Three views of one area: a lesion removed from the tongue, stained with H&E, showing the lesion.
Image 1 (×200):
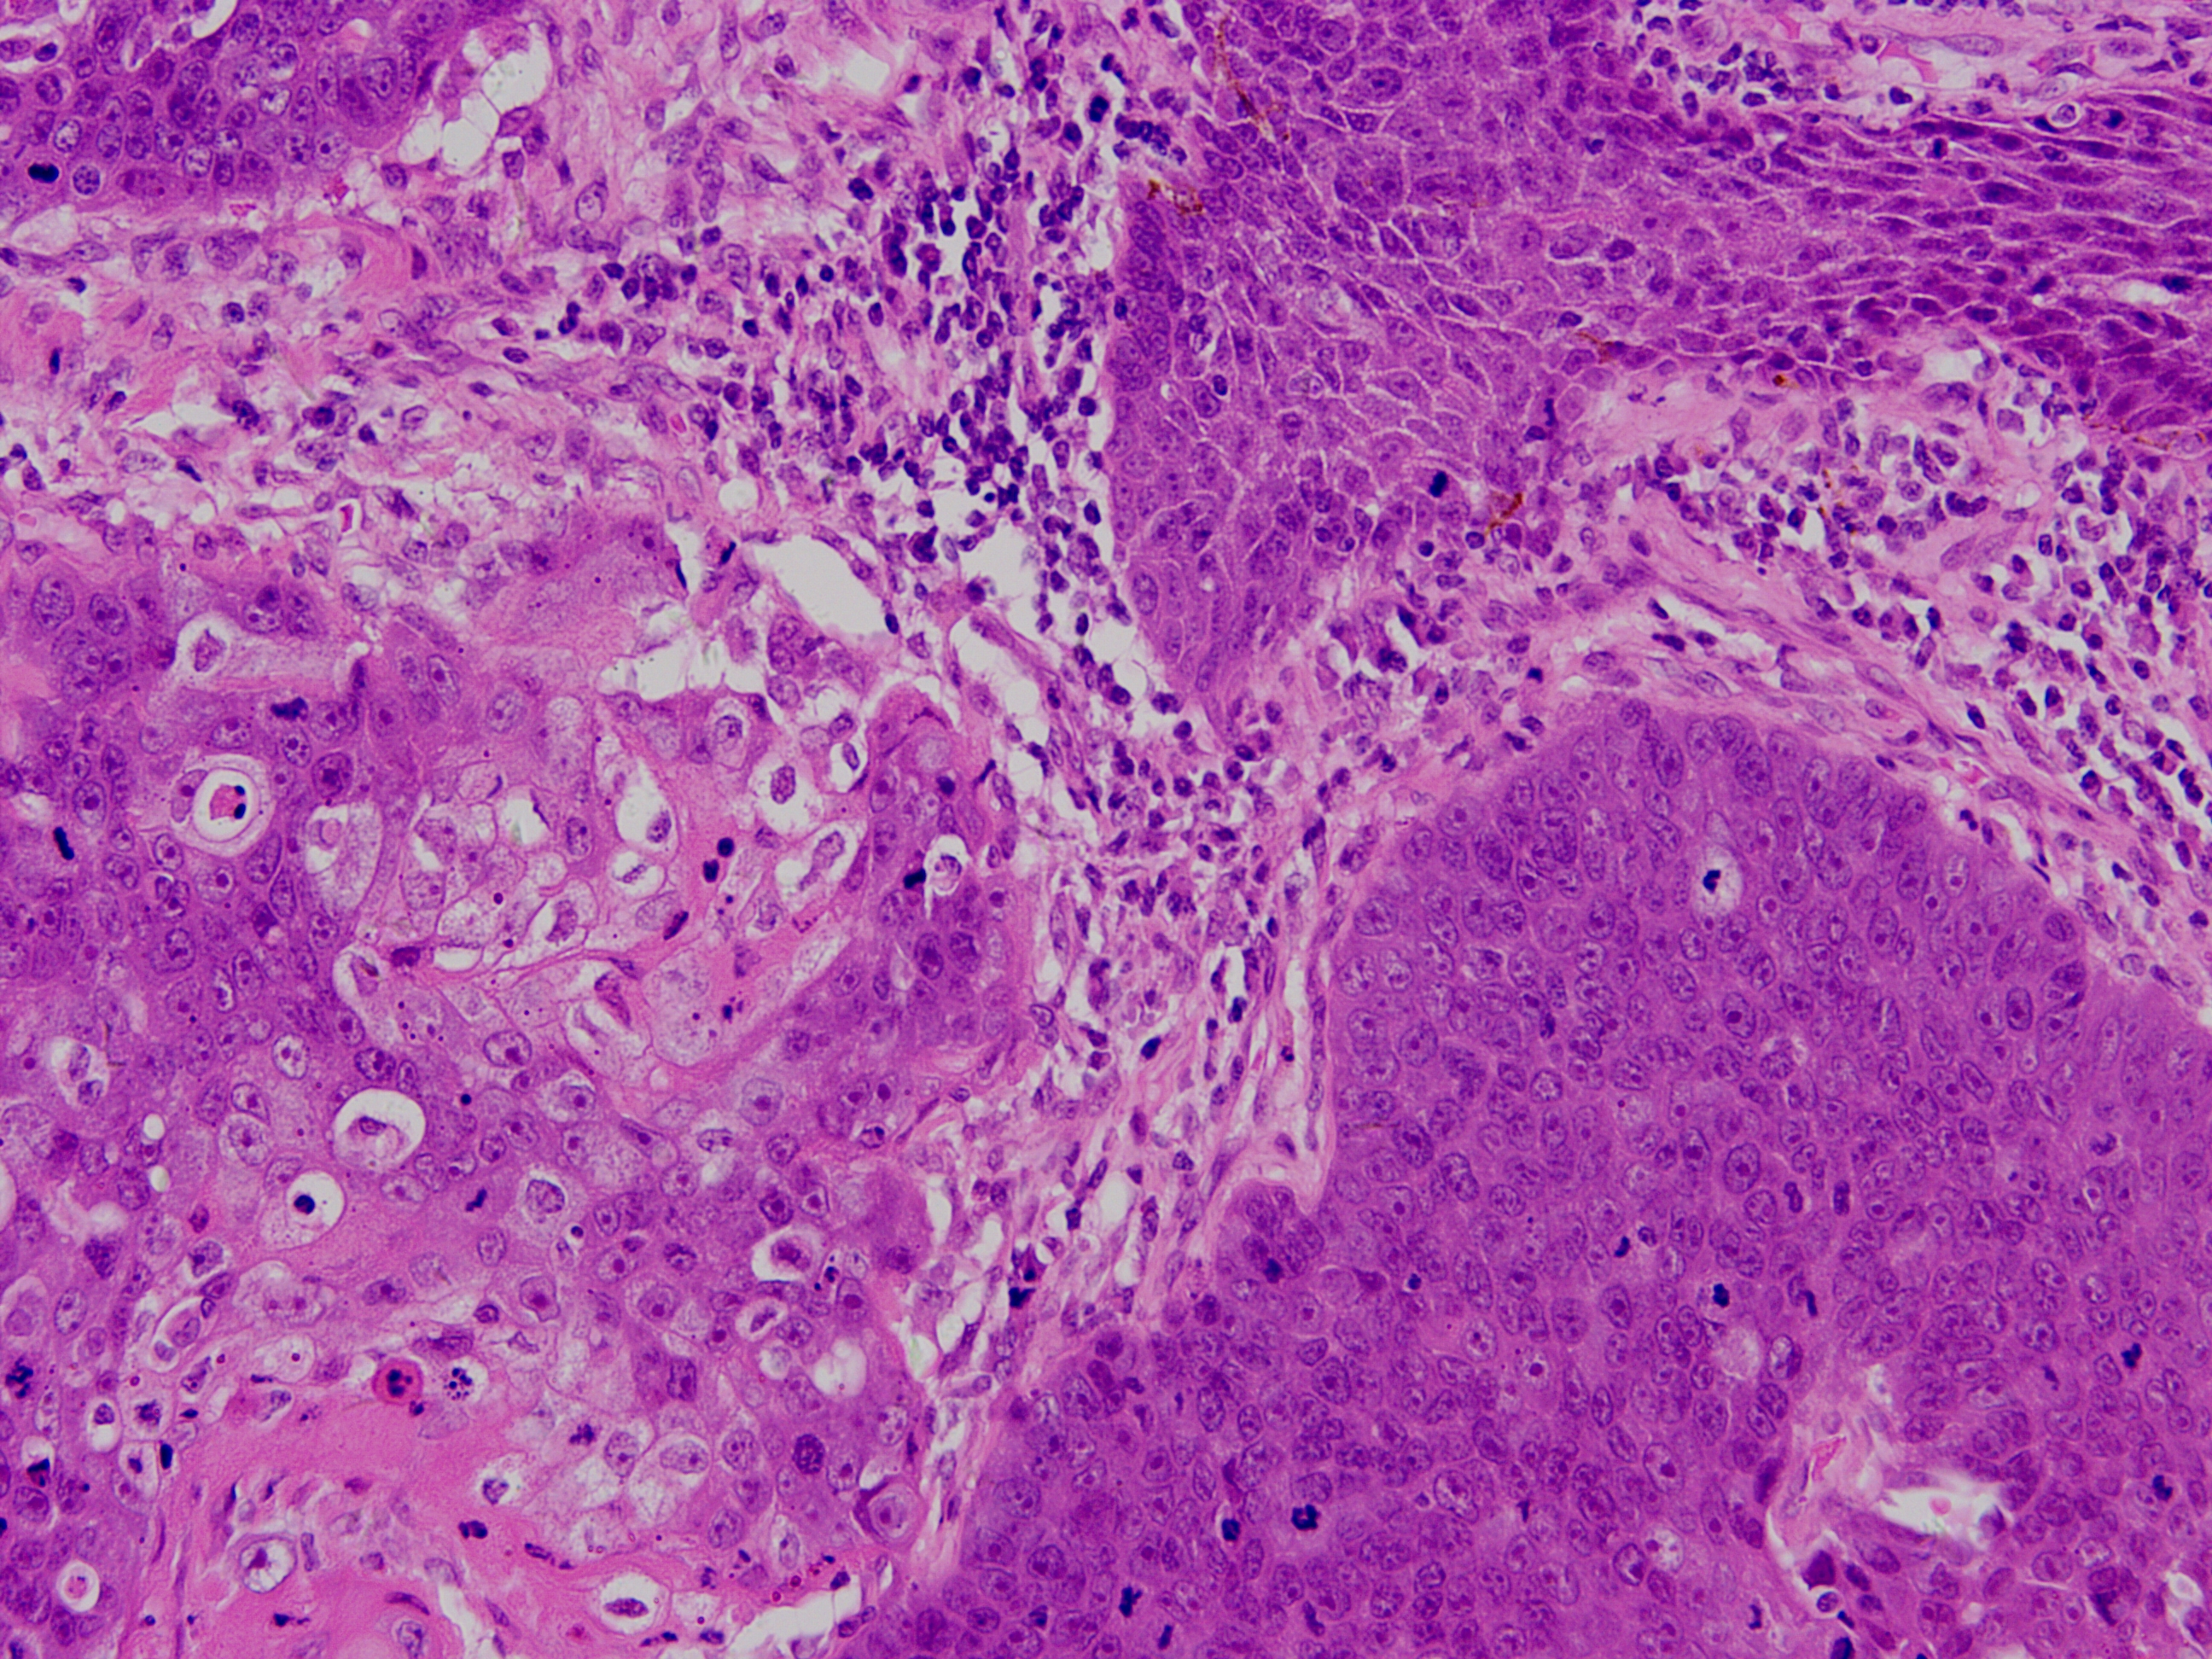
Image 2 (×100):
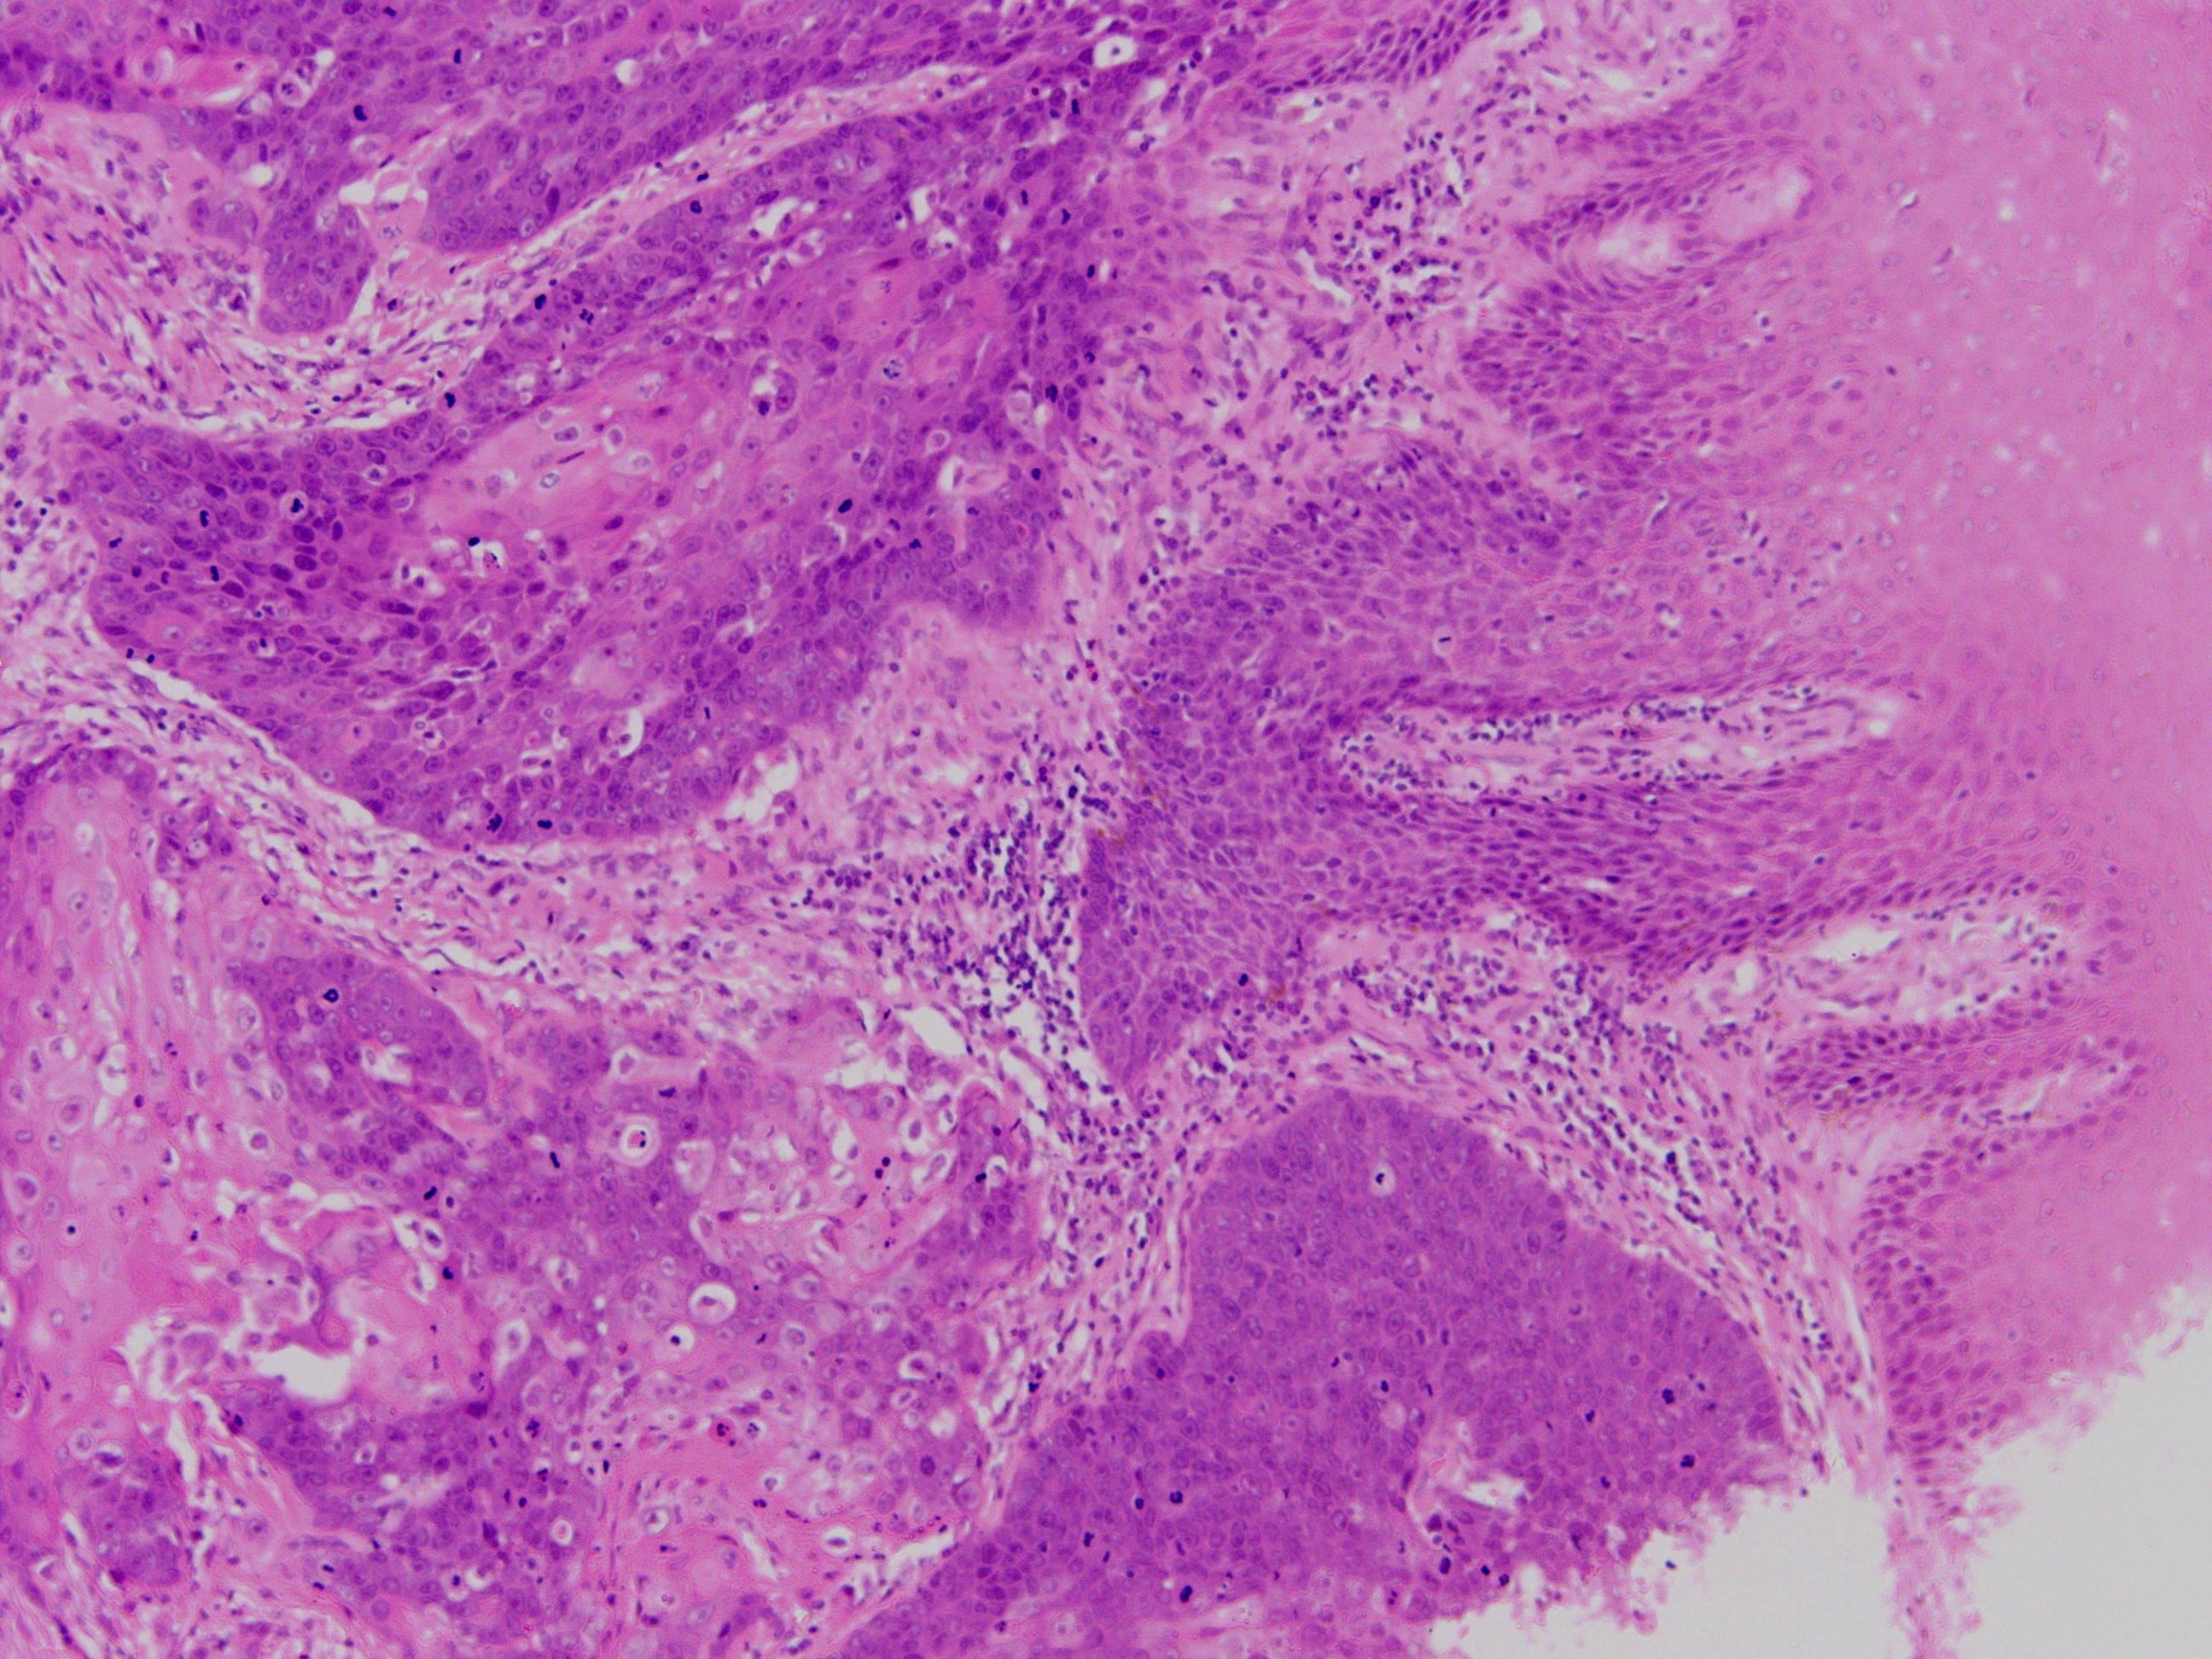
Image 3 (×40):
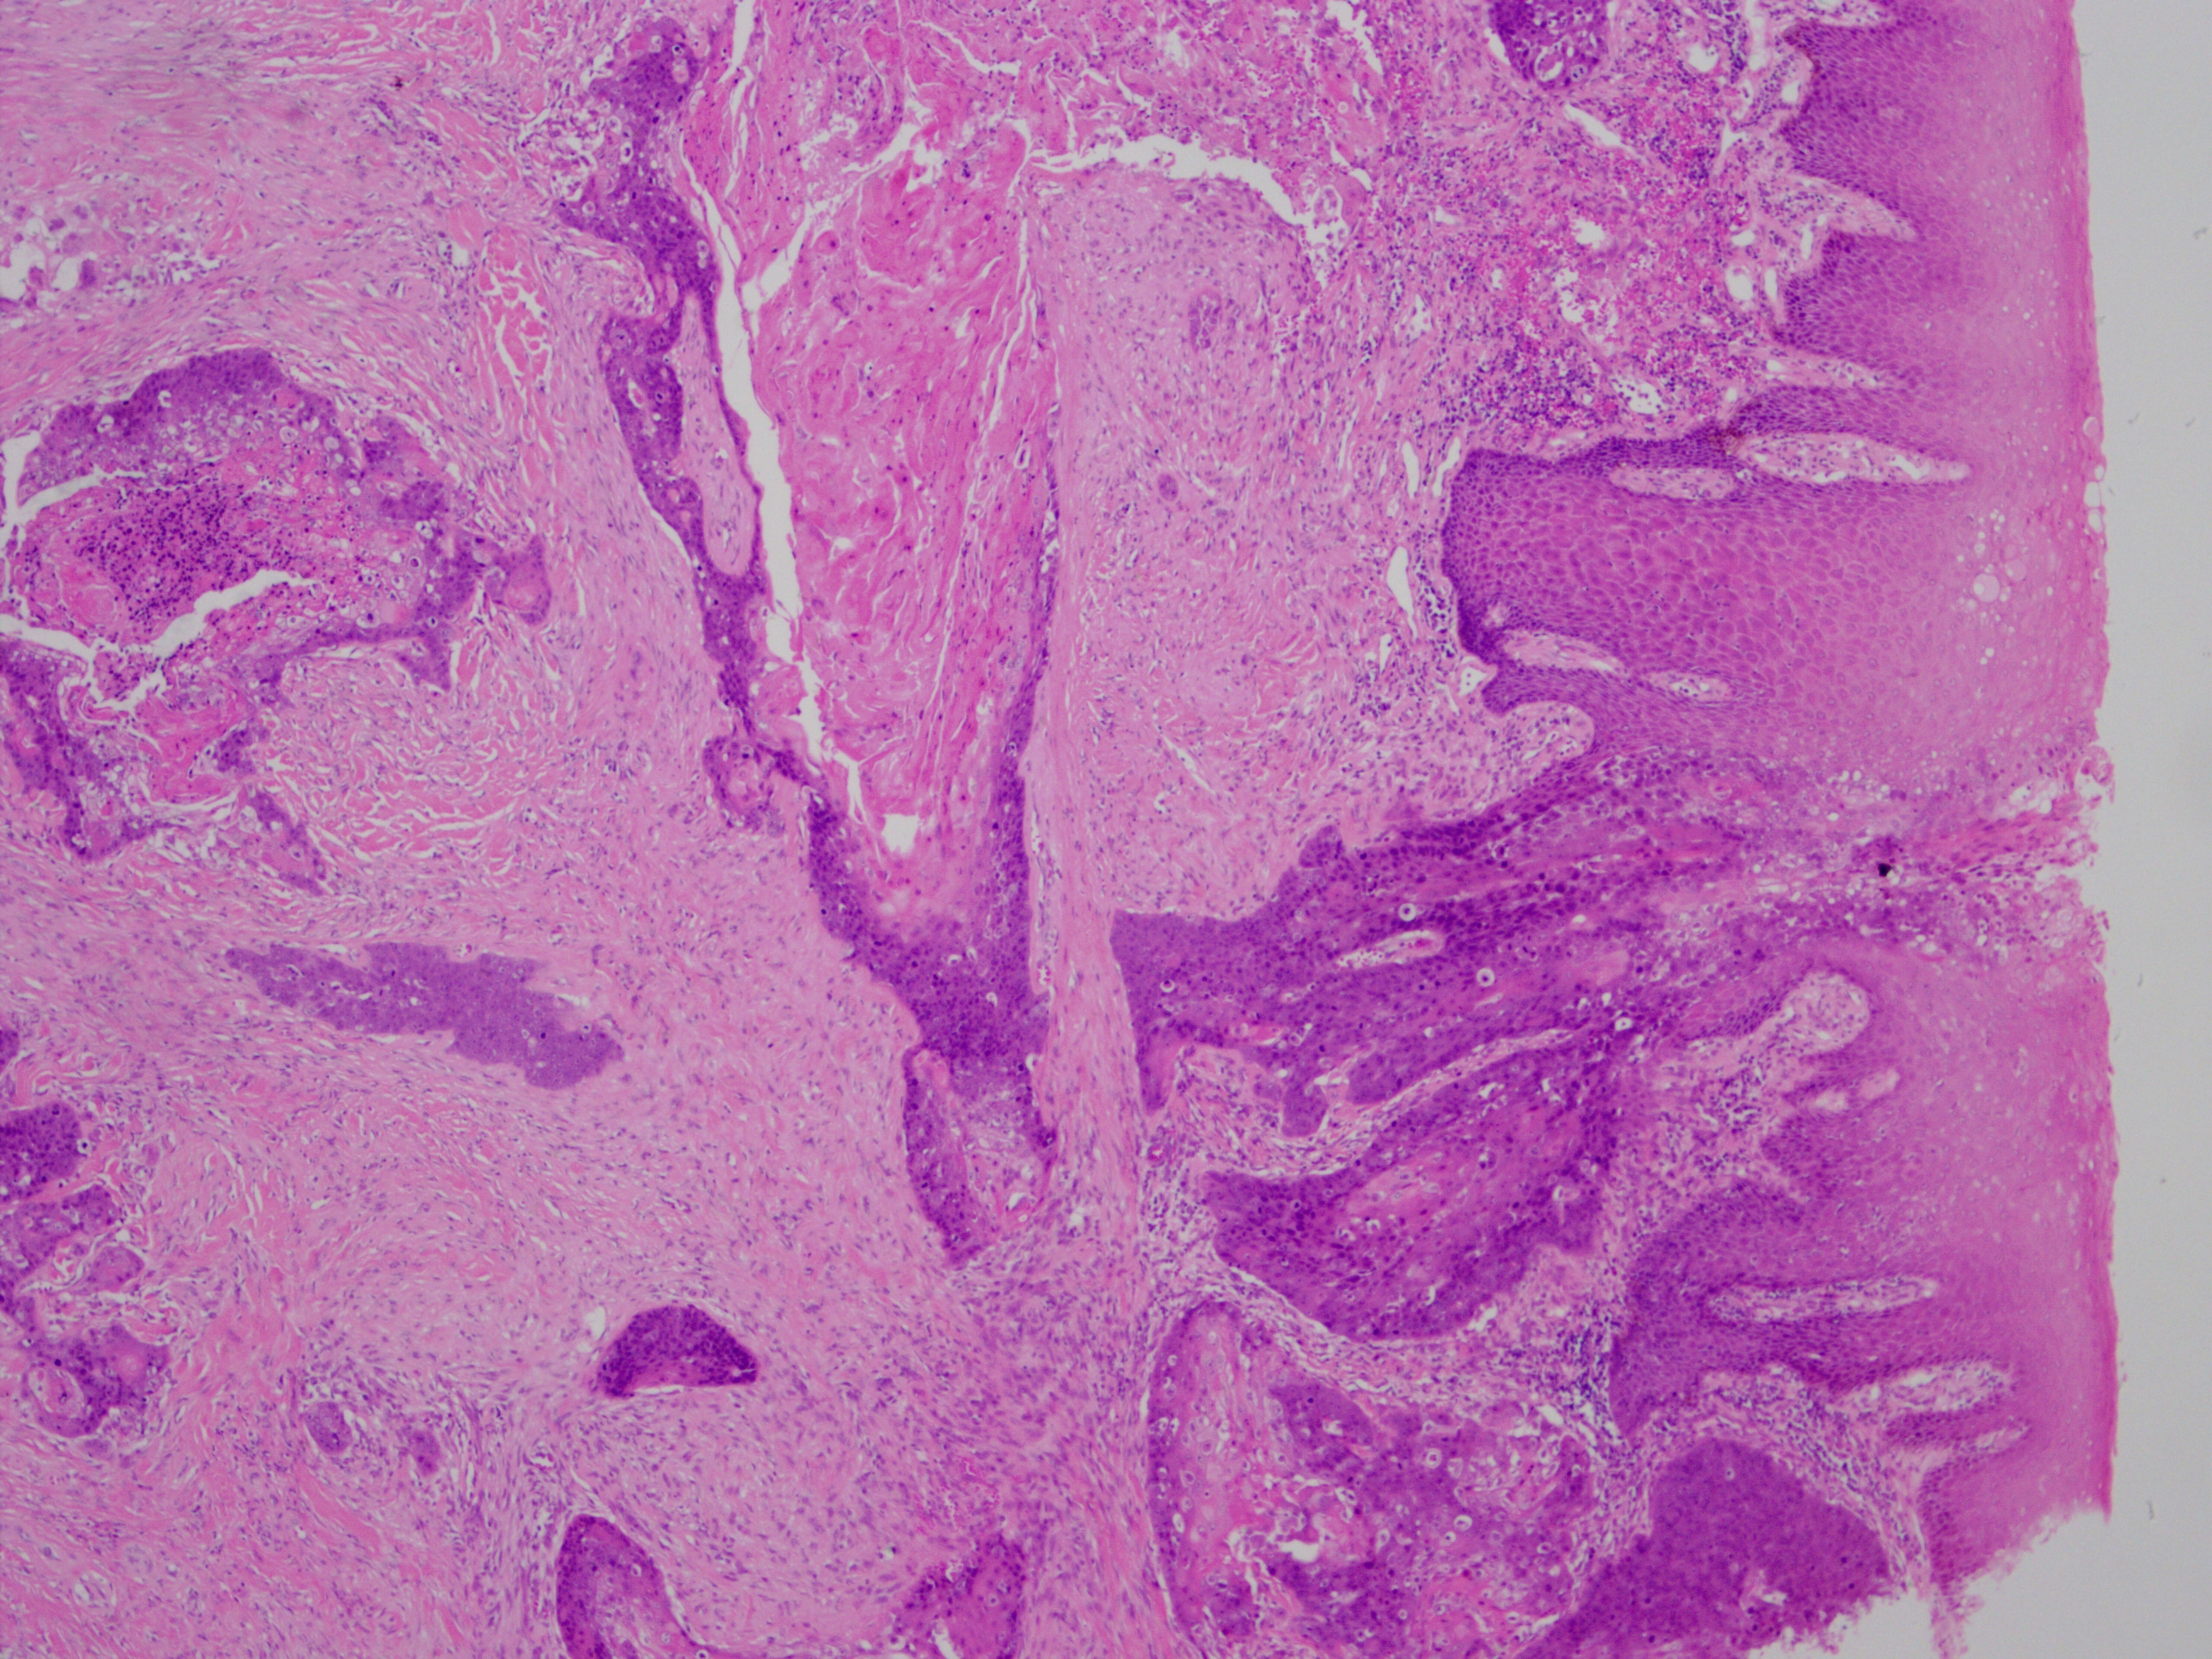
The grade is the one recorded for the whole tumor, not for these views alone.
The diagnosis is well differentiated squamous cell carcinoma of the tongue.